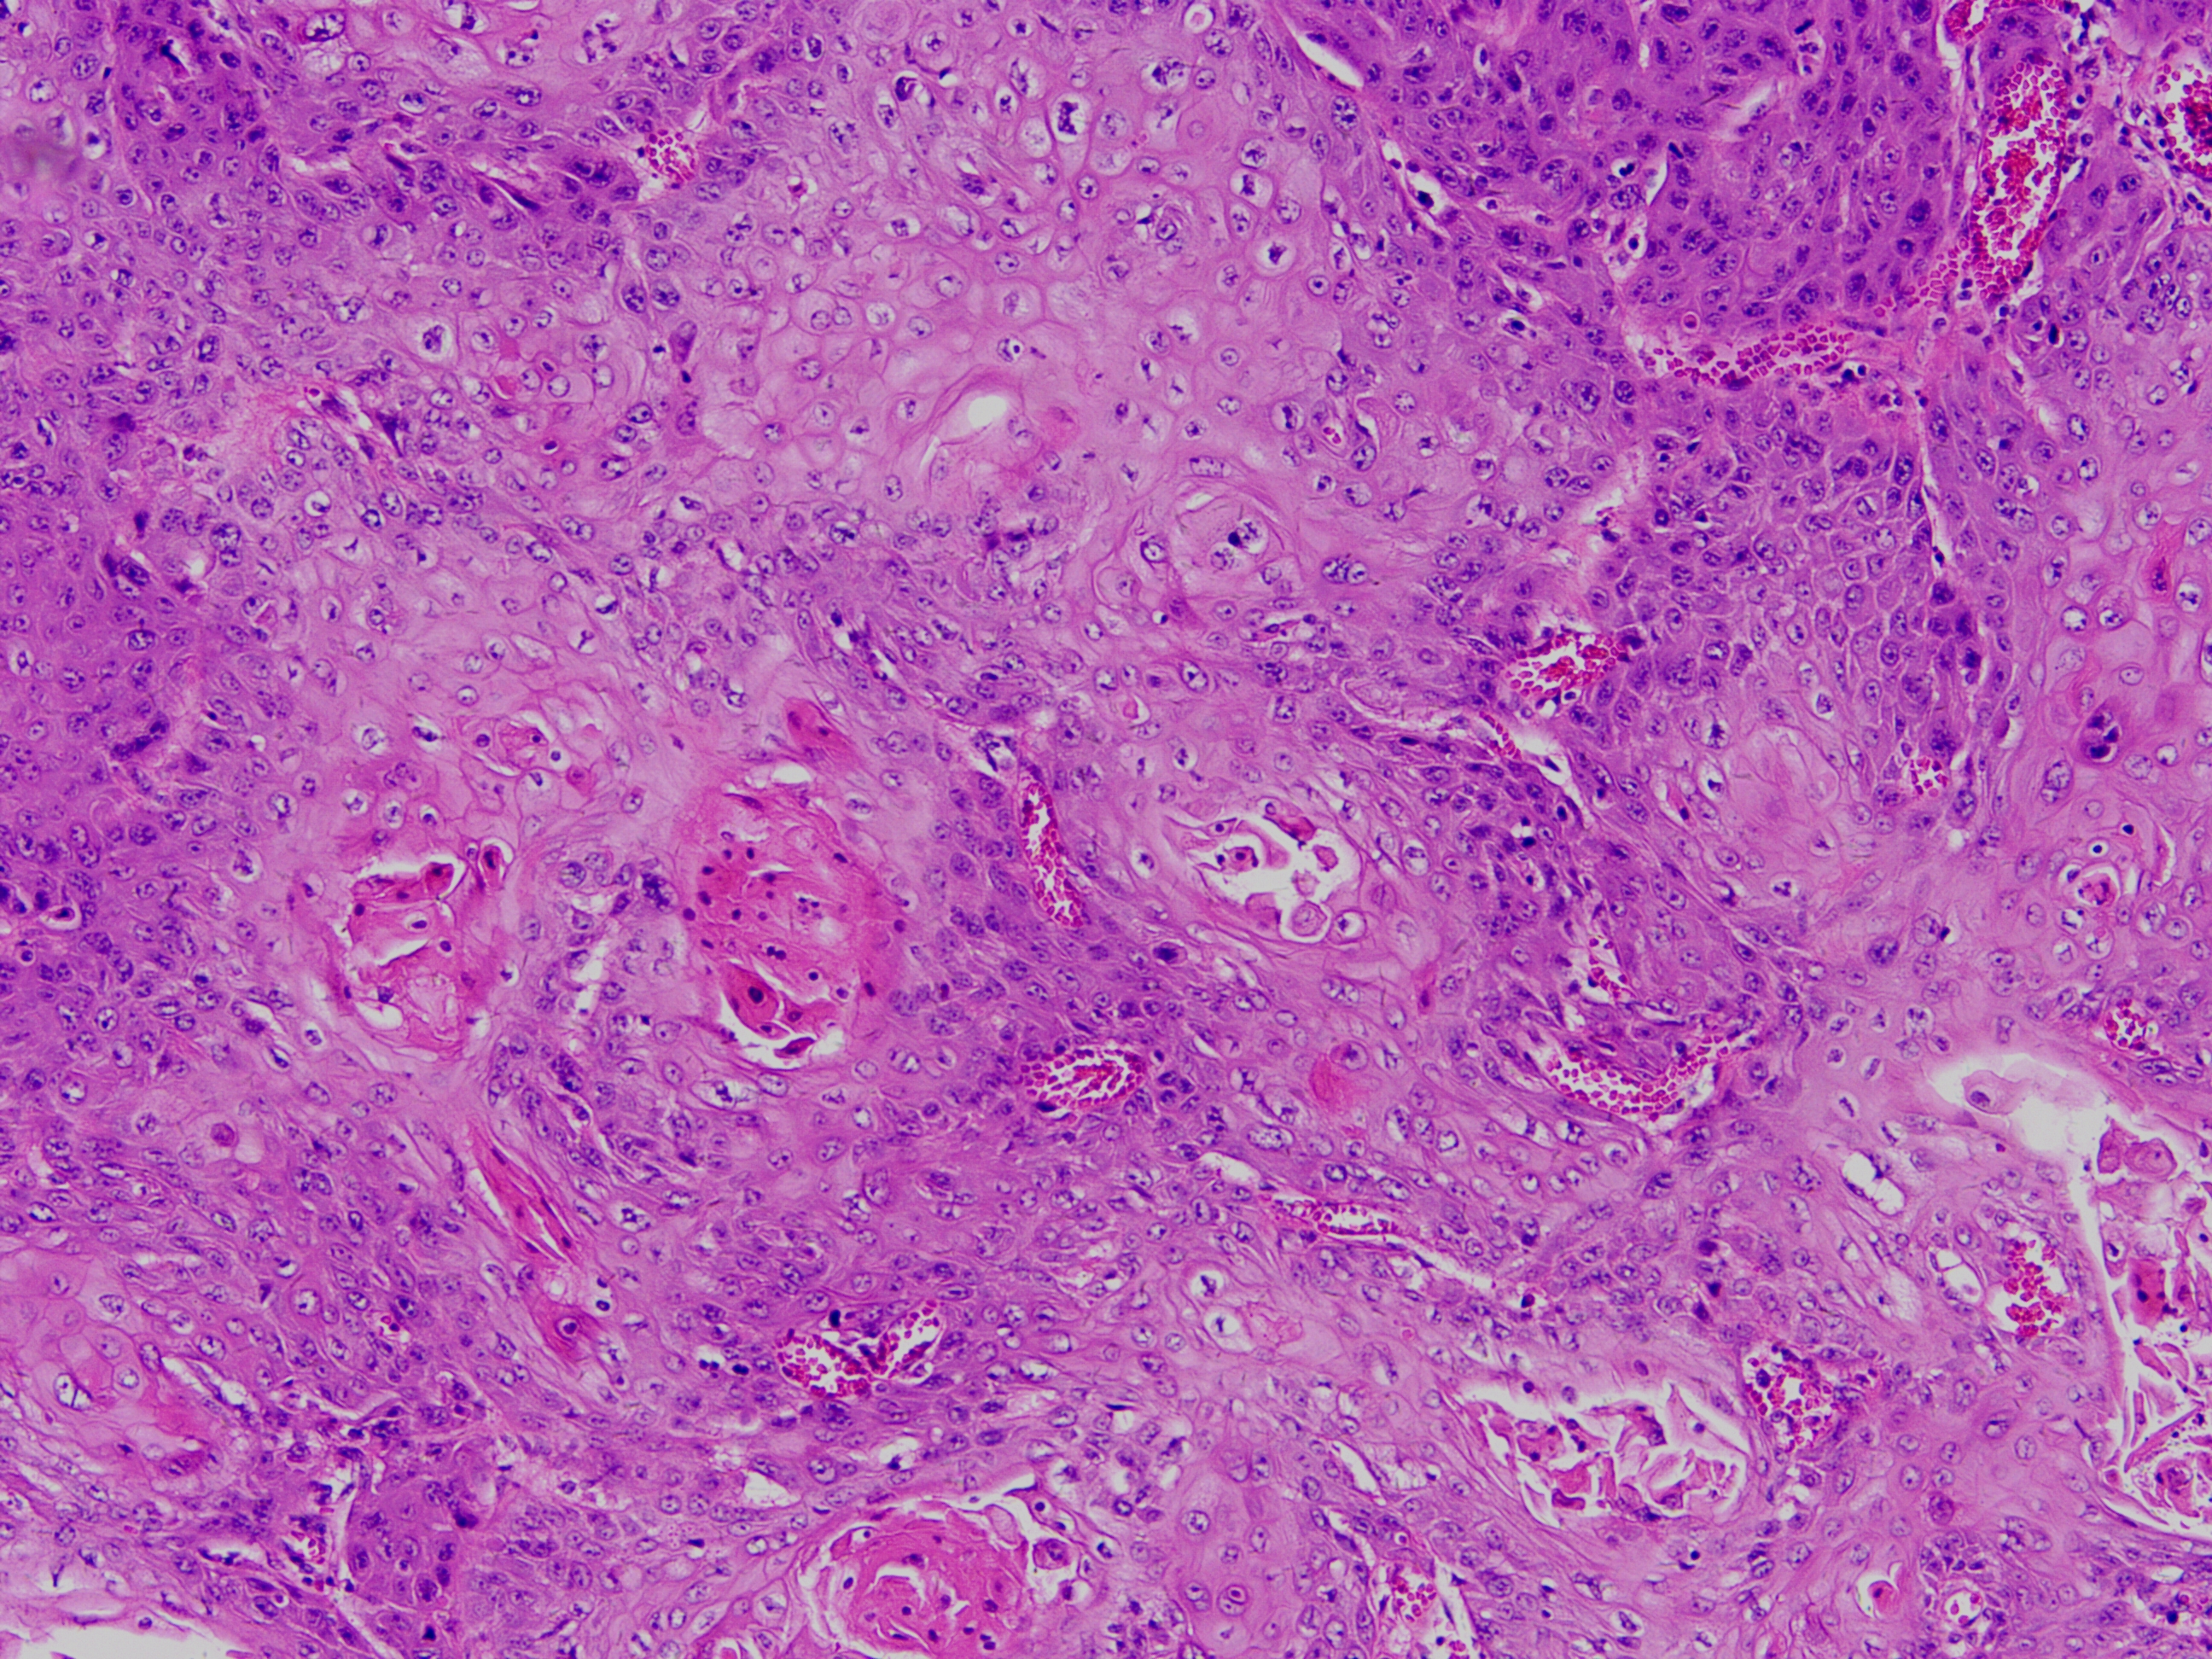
(H&E, total magnification 100×)
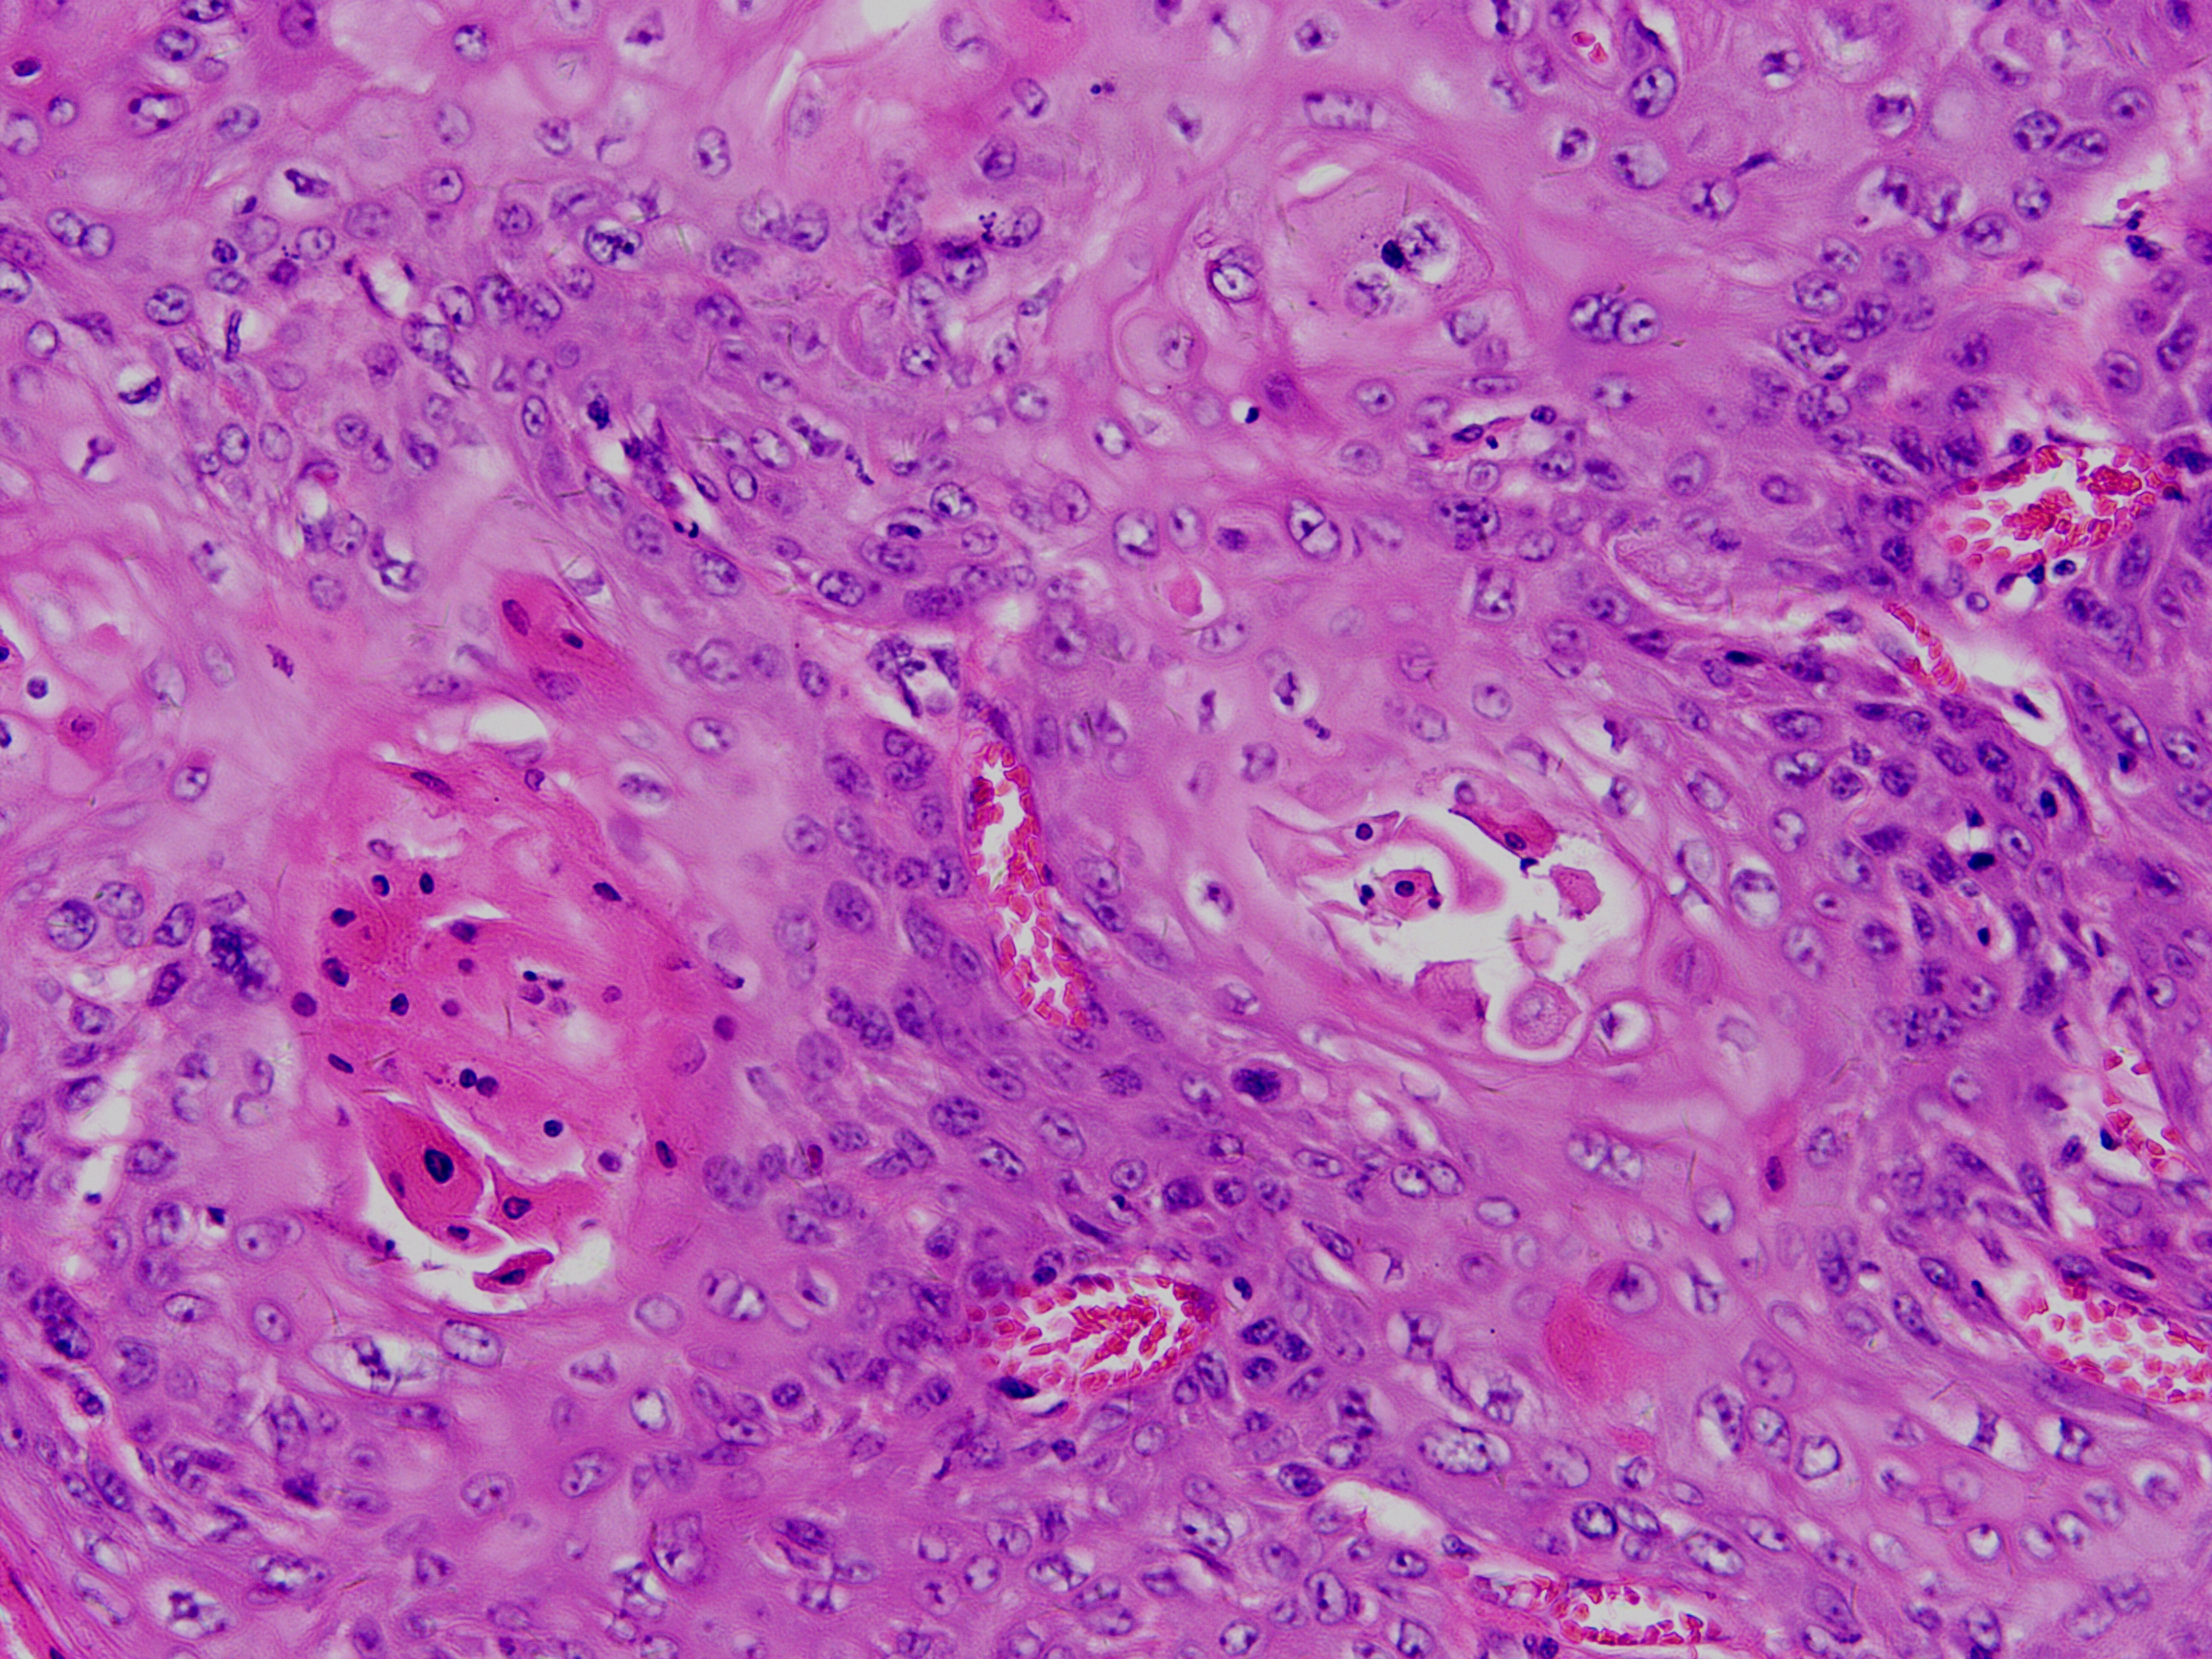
(H&E, total magnification 200×)
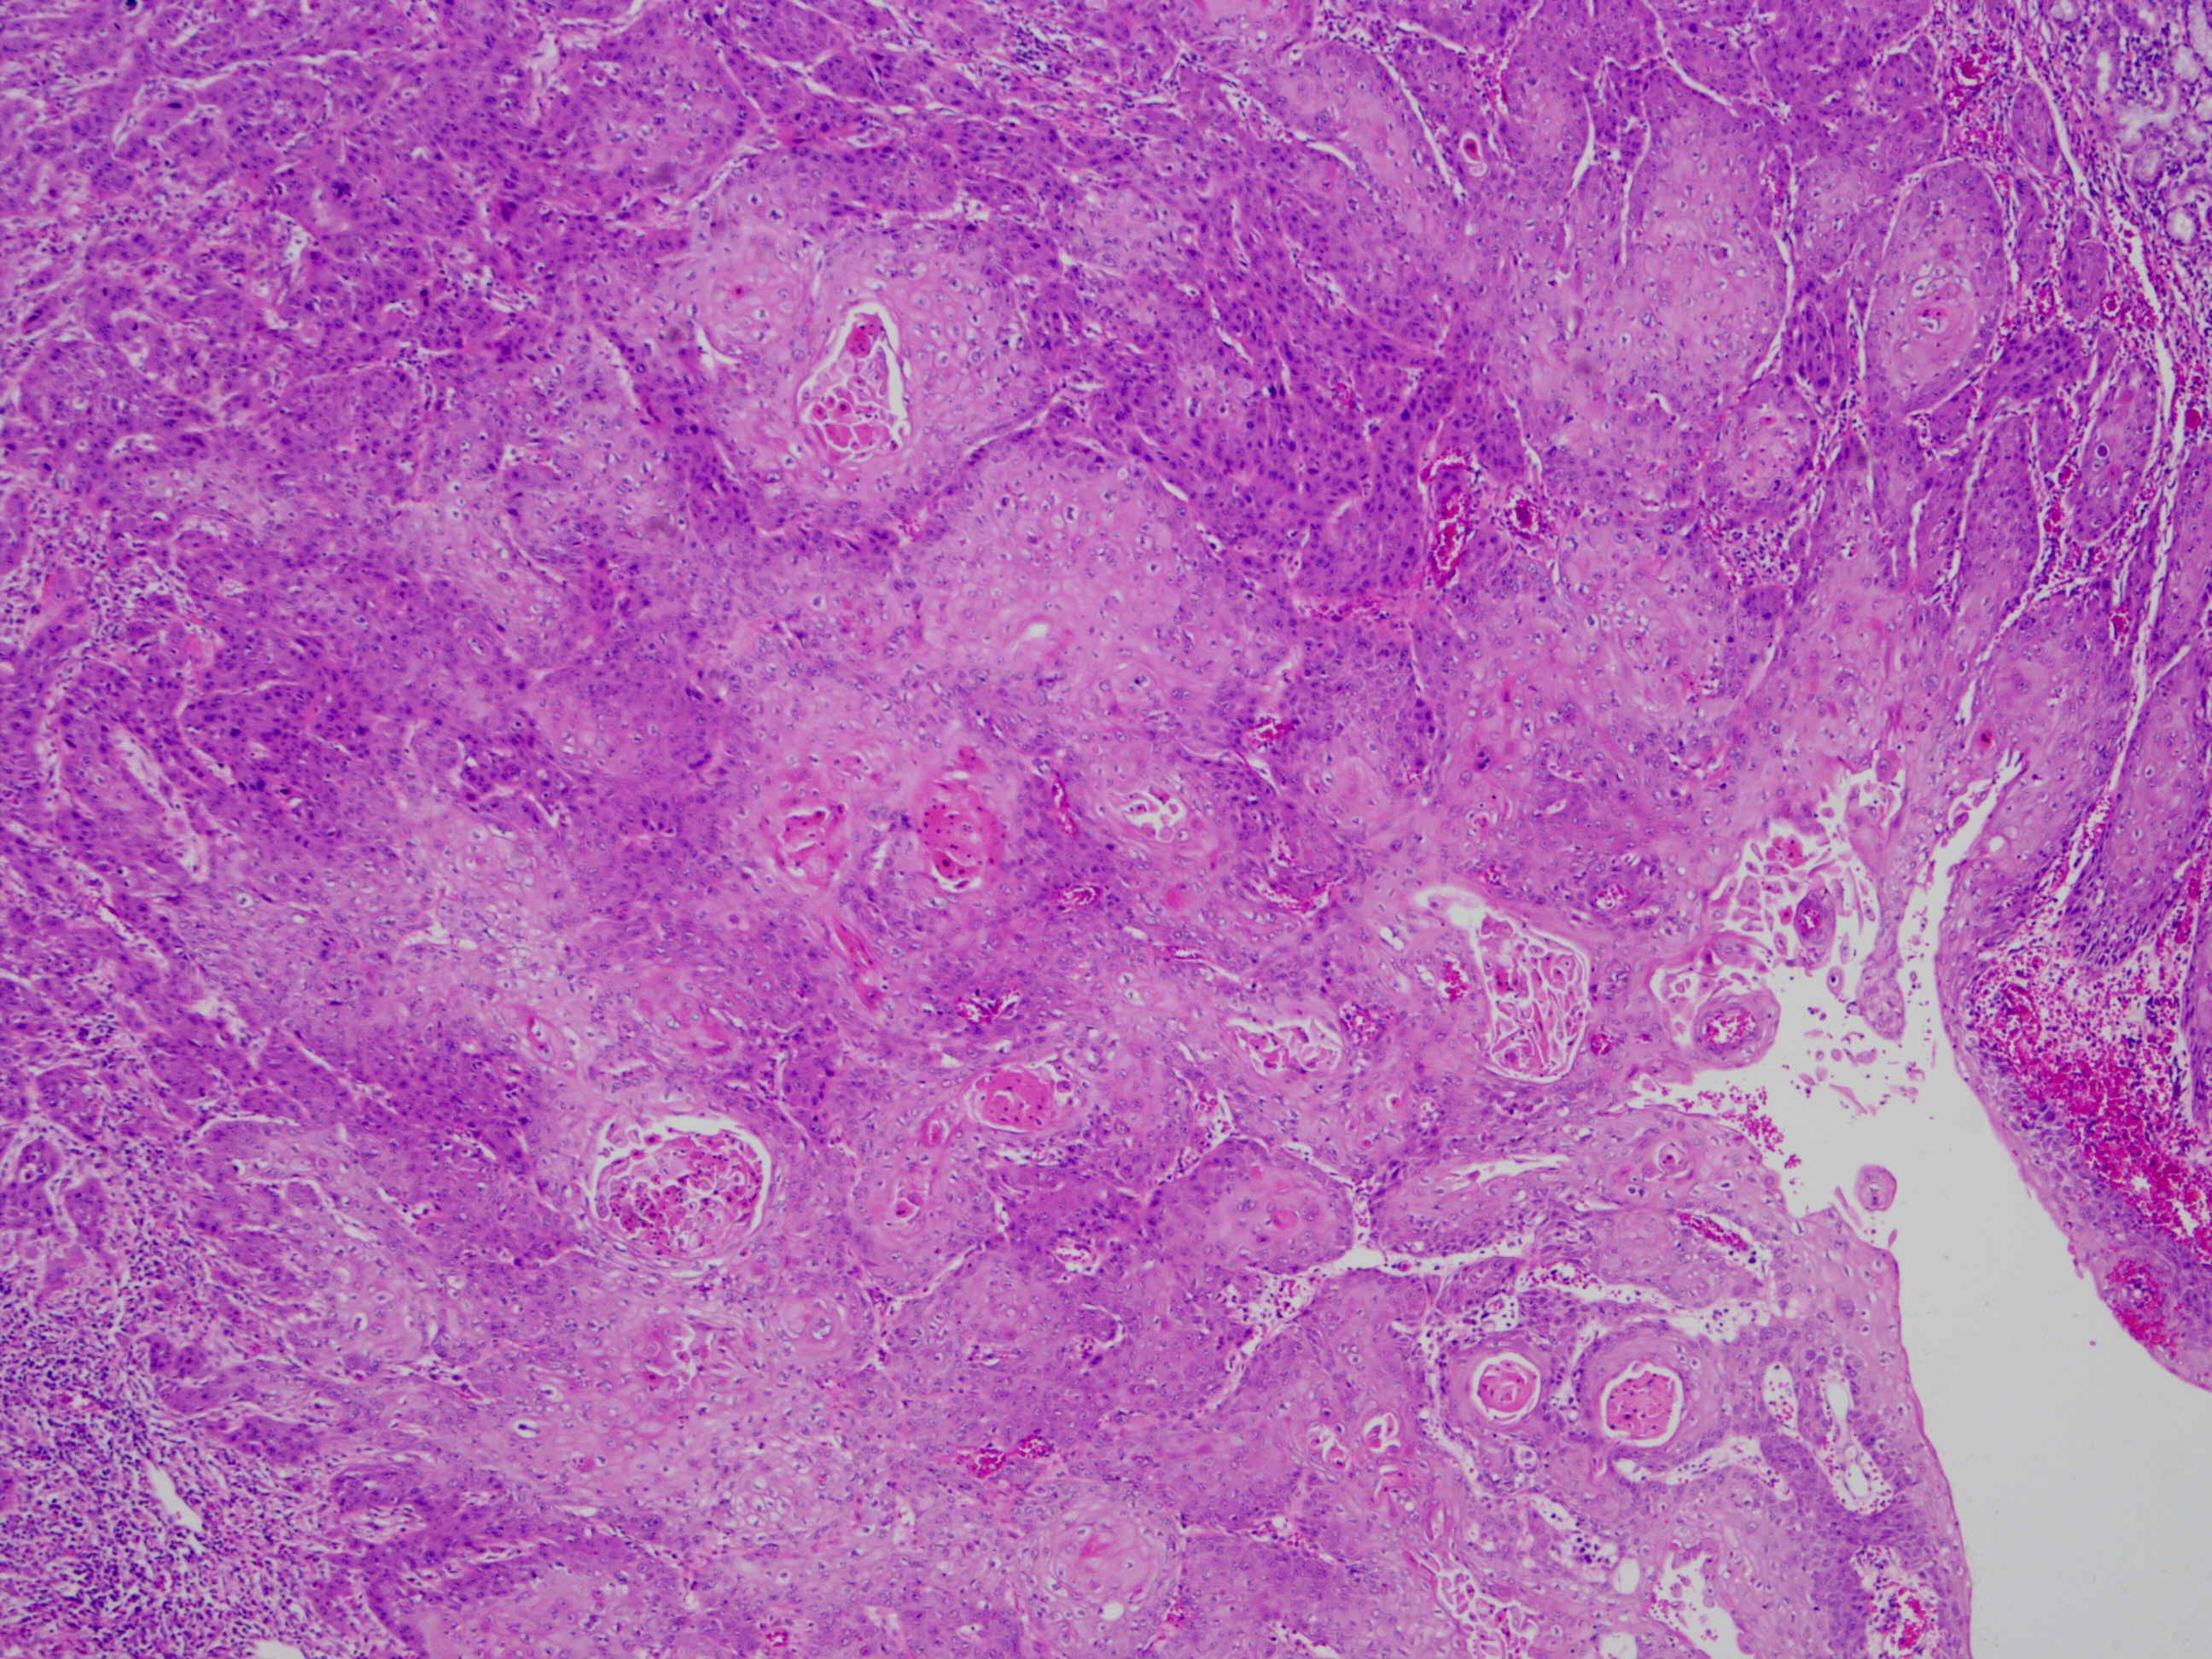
(H&E, total magnification 40×)
H&E section from the buccal mucosa showing the tumor core.
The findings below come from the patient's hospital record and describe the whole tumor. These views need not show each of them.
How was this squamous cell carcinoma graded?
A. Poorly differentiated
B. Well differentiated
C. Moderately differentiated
Answer: C. Moderately differentiated.
The record shows no perineural invasion (PNI), vascular invasion or metastasis to head and neck lymph nodes. The resection margin was recorded as clear of tumor.